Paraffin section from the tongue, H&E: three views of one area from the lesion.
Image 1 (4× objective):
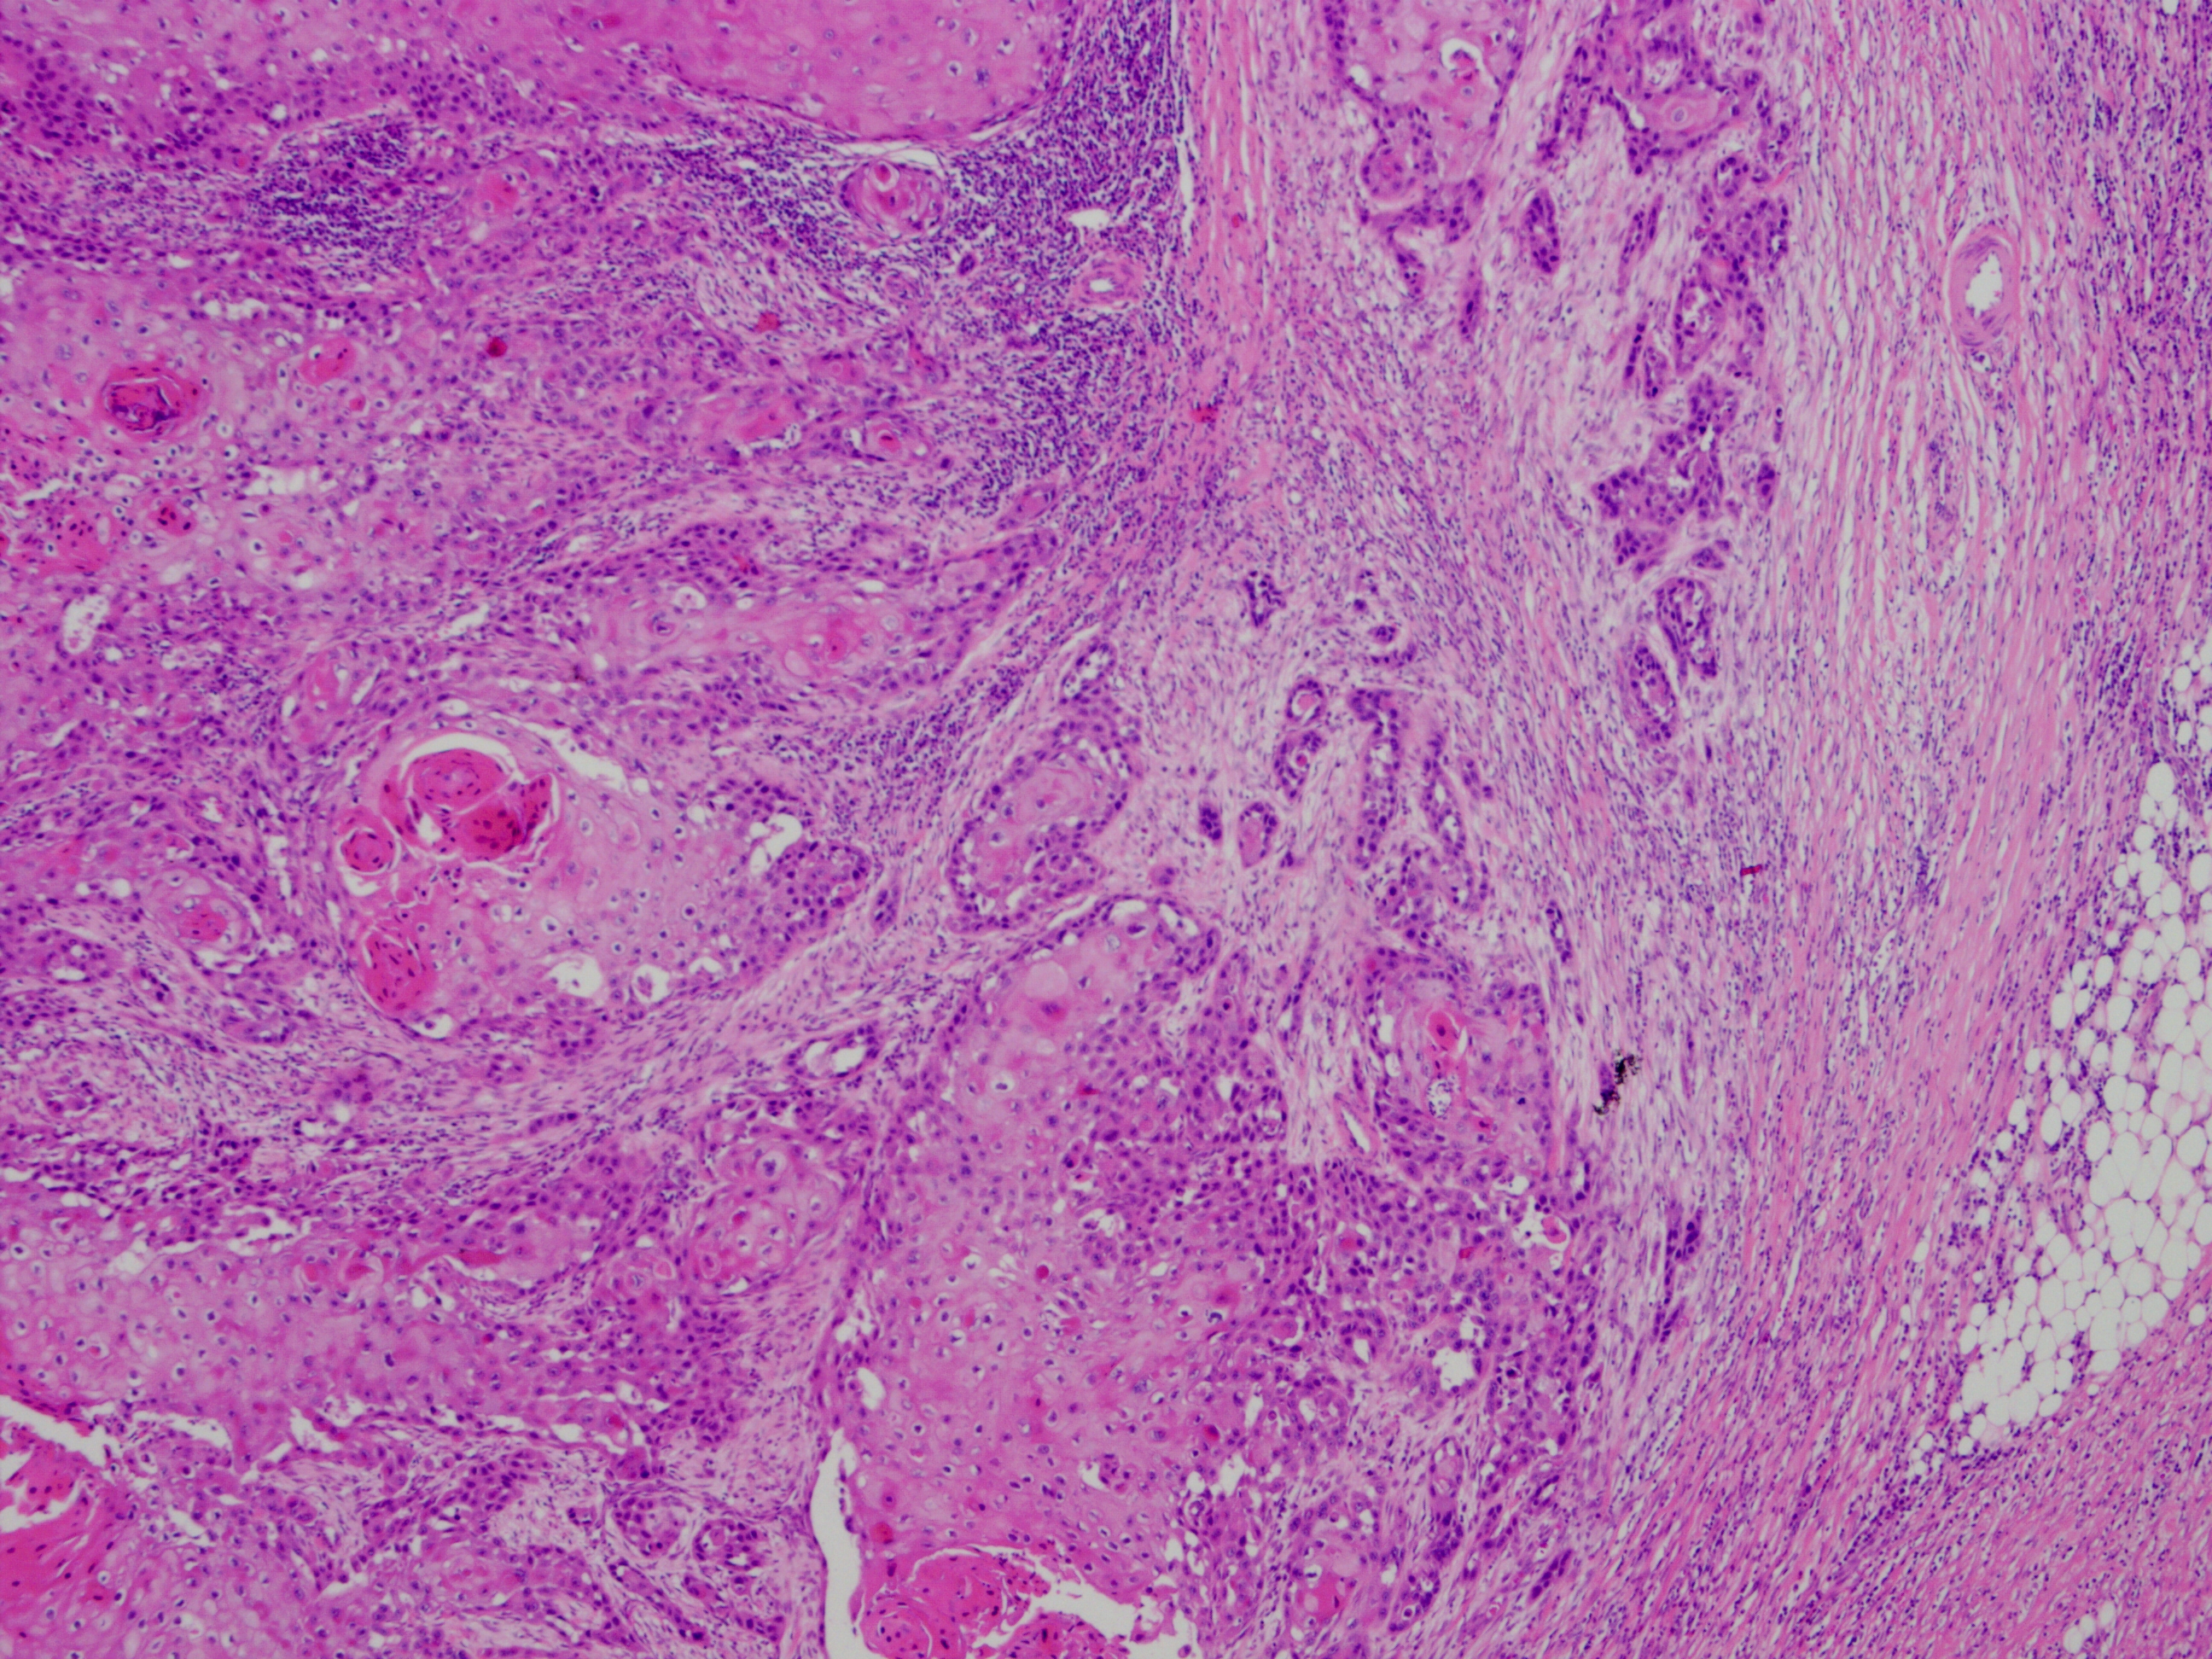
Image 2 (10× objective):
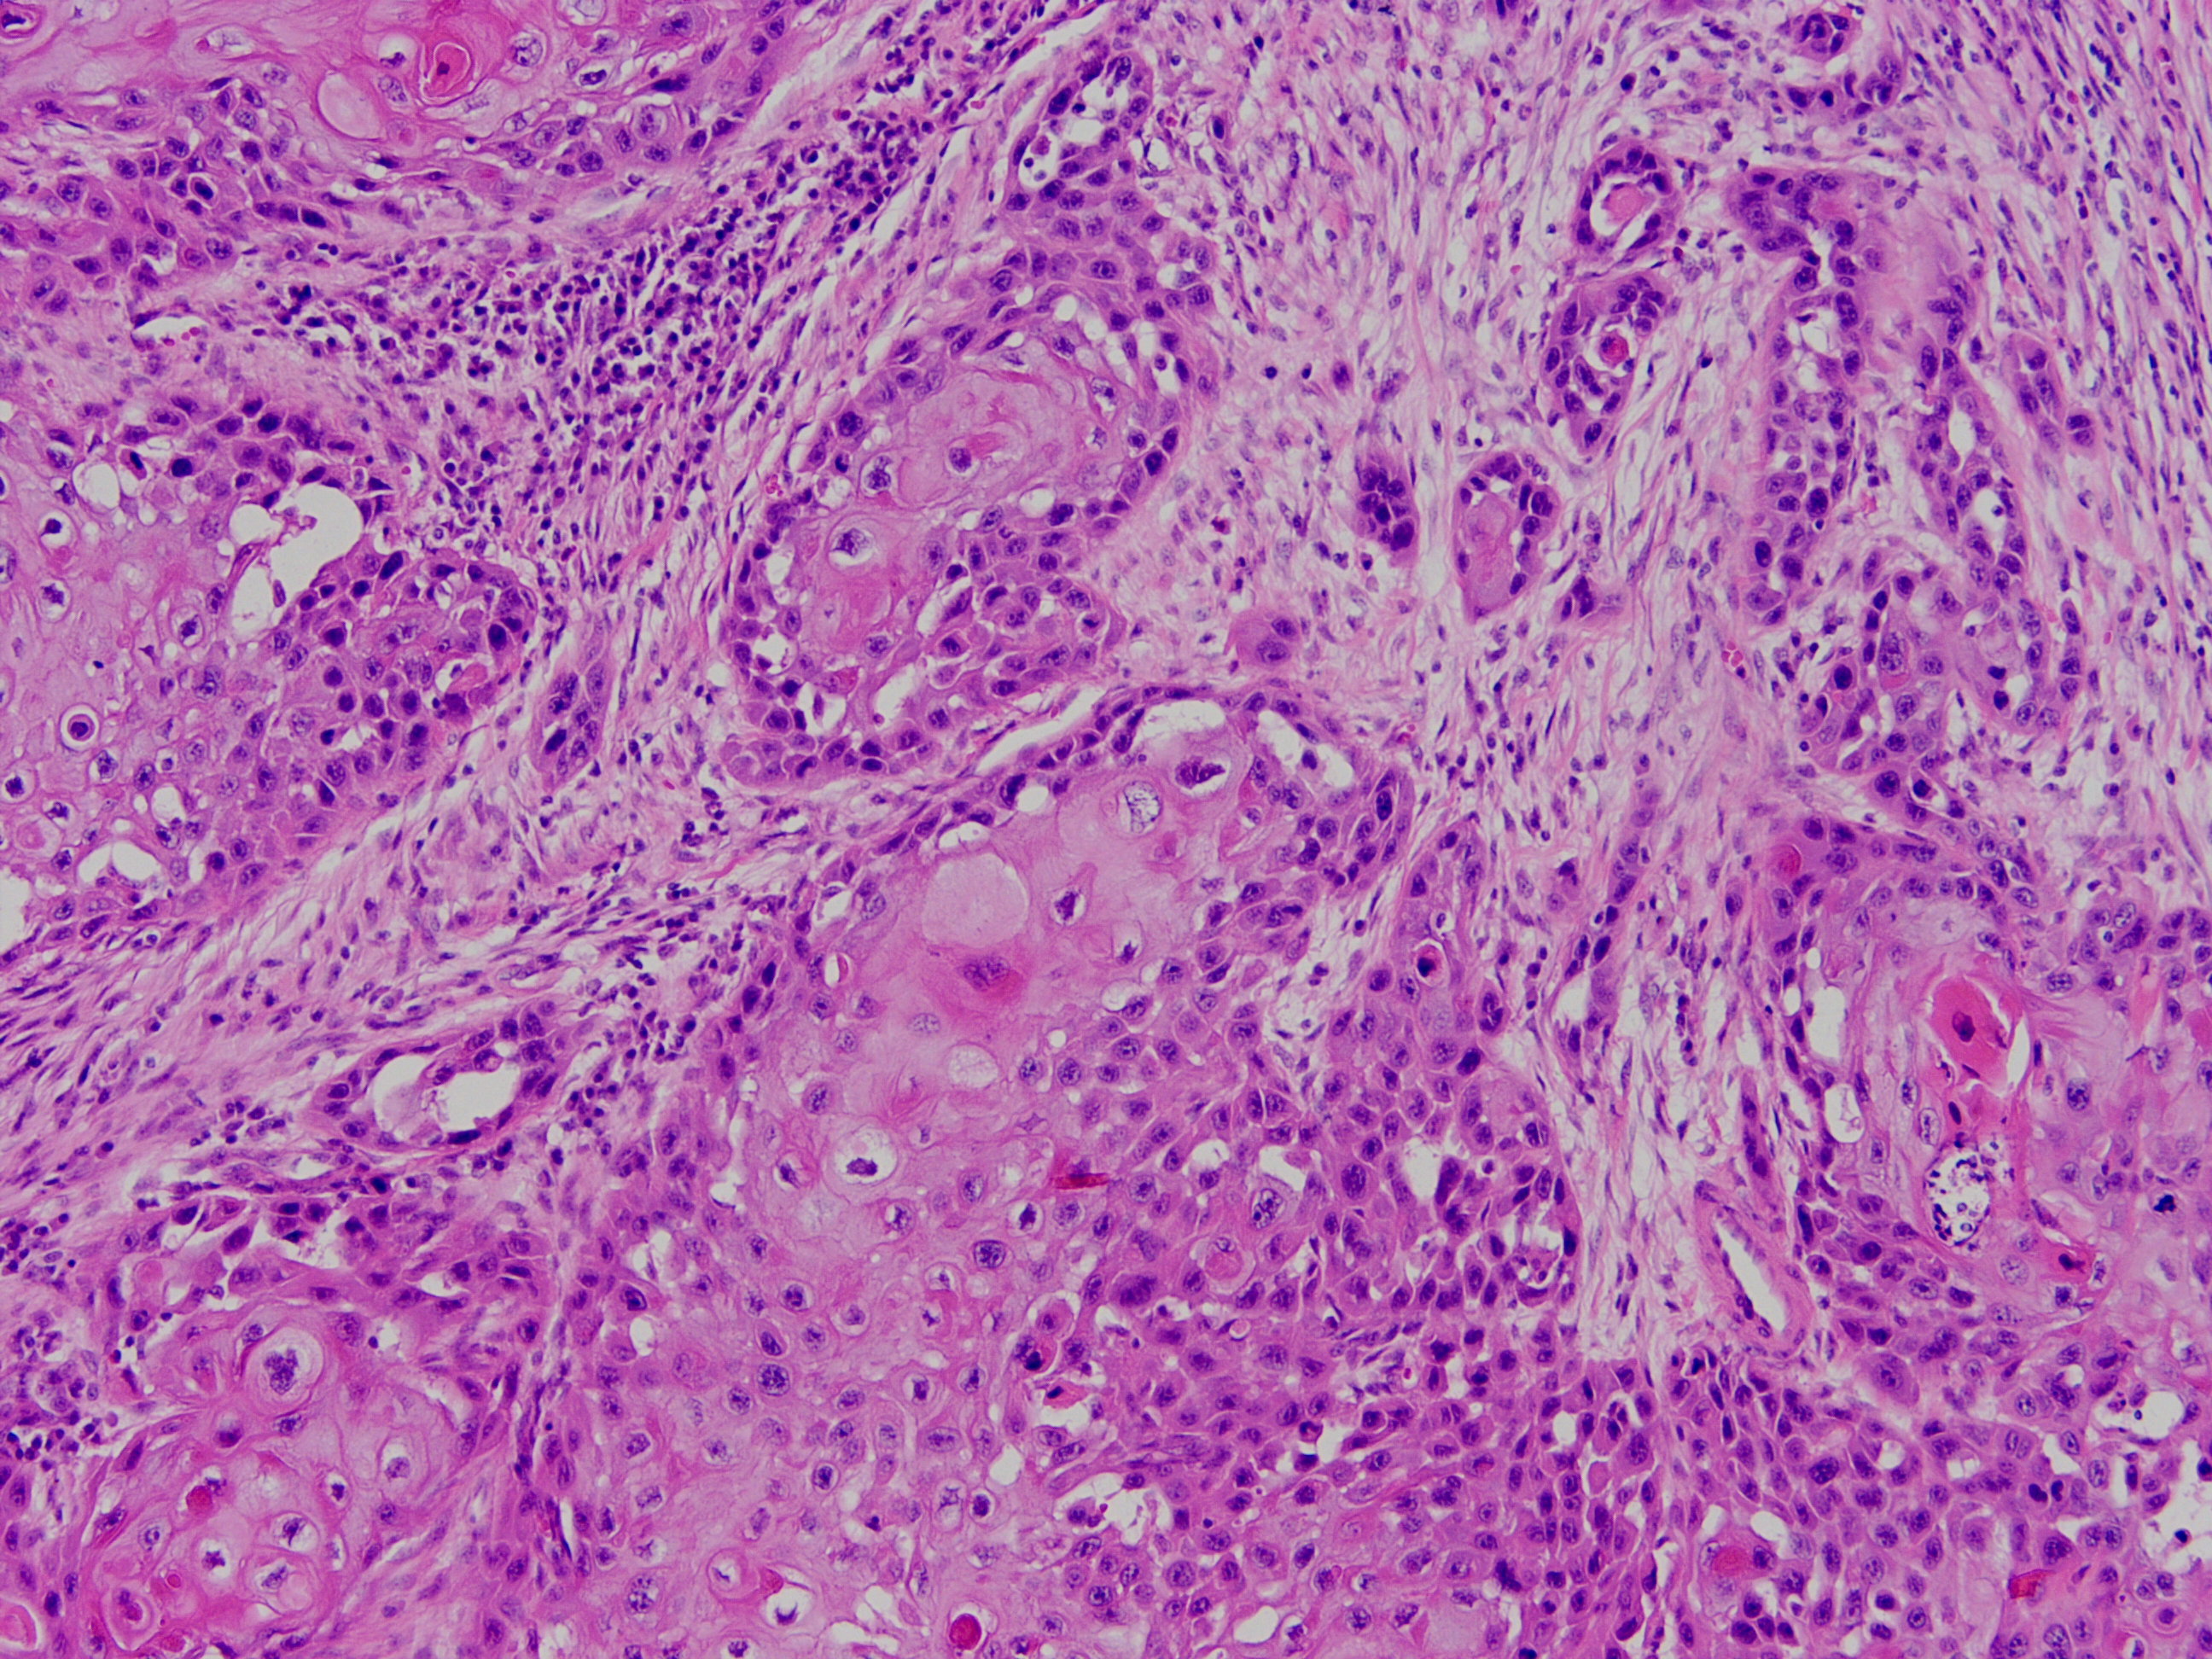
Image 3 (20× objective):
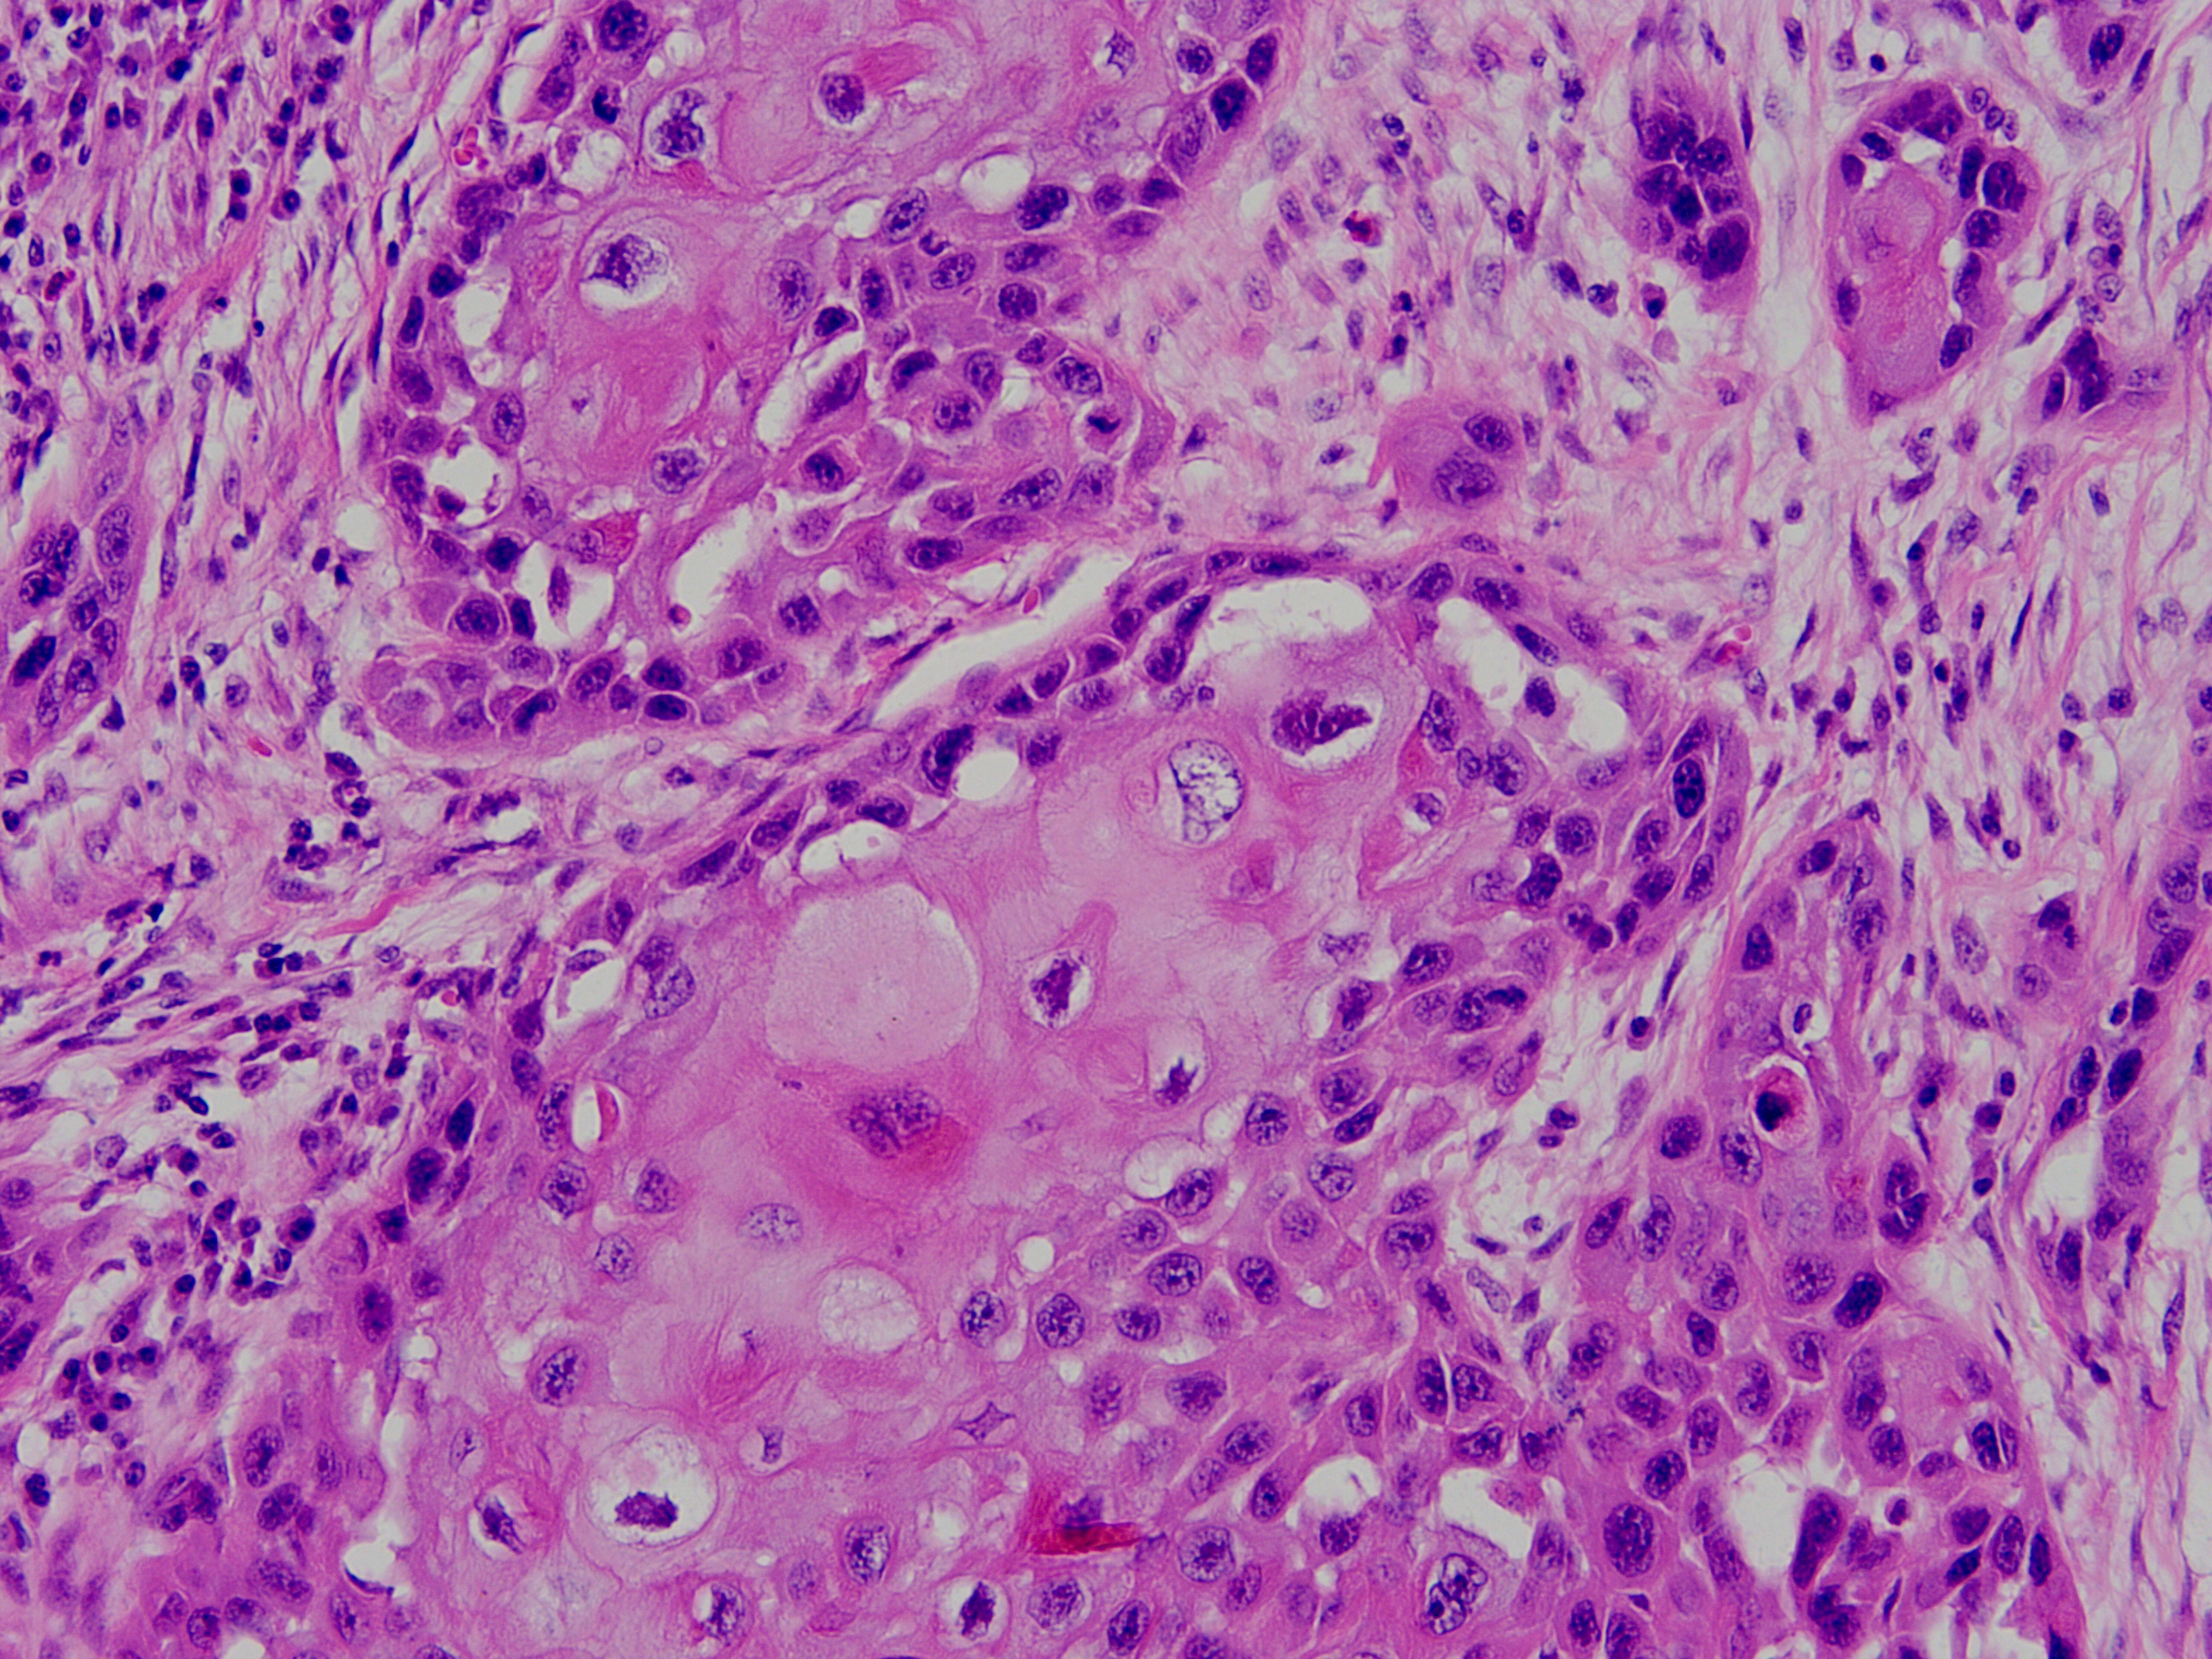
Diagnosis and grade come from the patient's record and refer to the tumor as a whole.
The tumor was diagnosed as squamous cell carcinoma (SCC), well differentiated.